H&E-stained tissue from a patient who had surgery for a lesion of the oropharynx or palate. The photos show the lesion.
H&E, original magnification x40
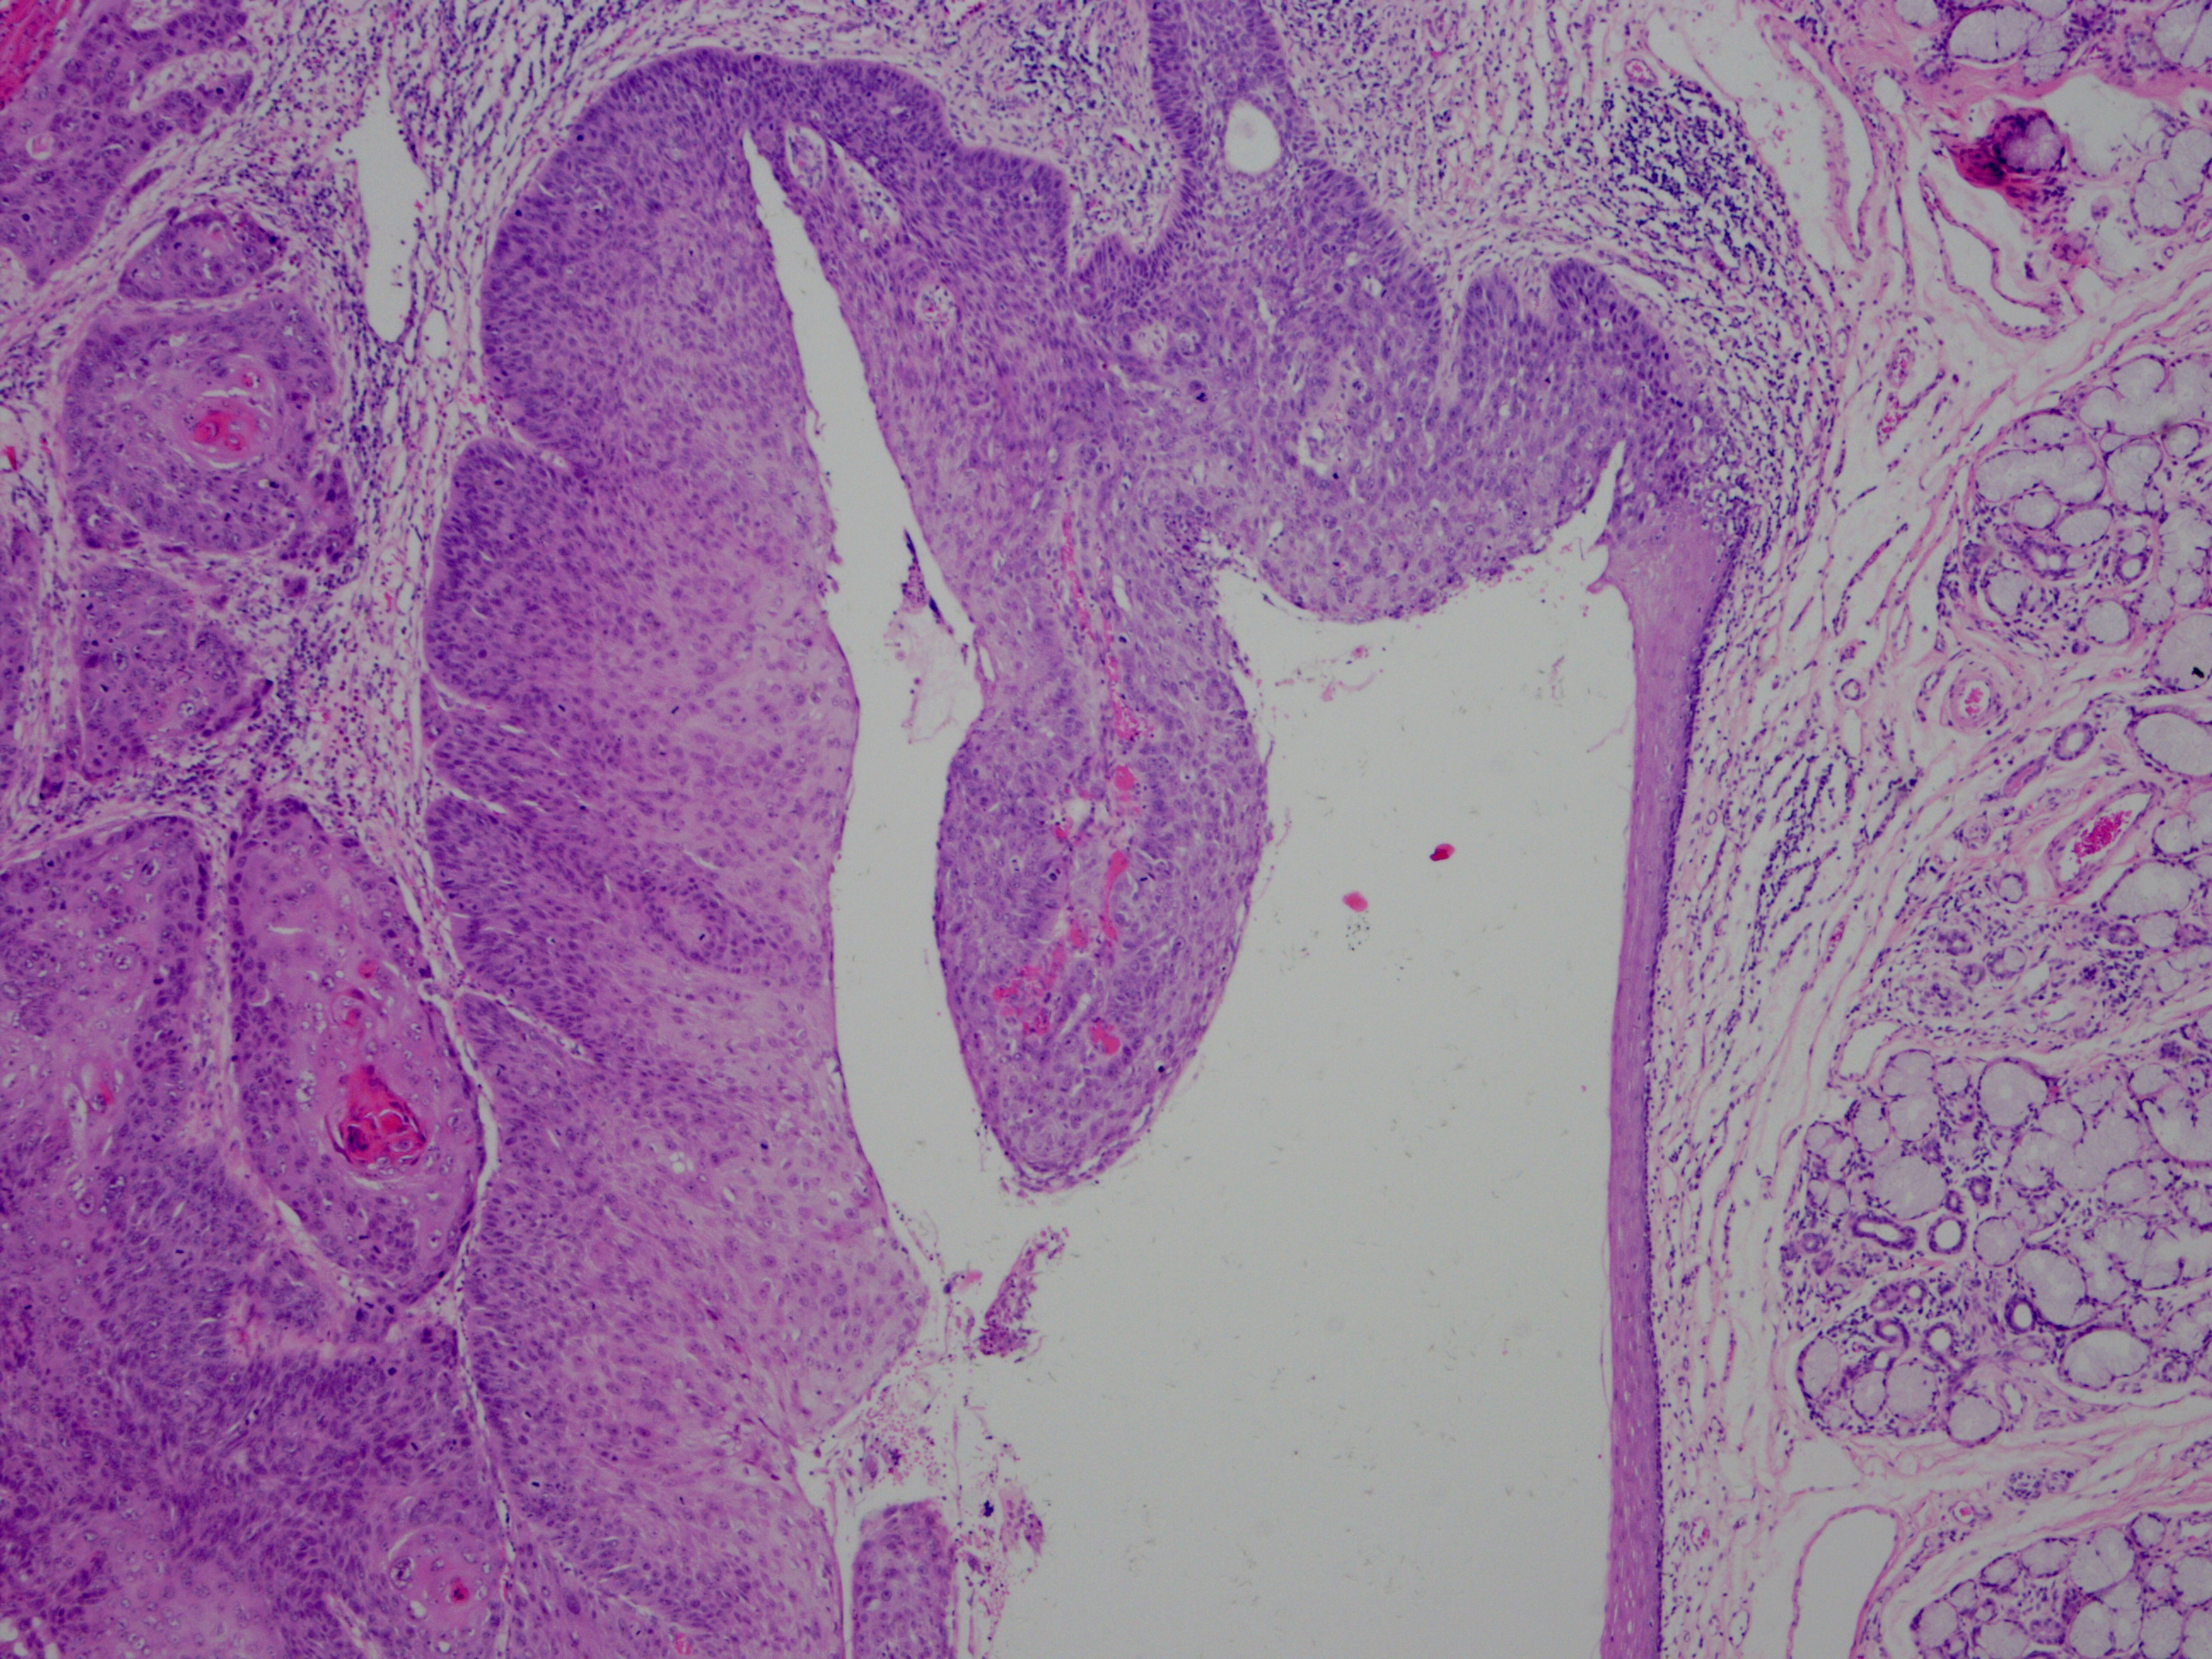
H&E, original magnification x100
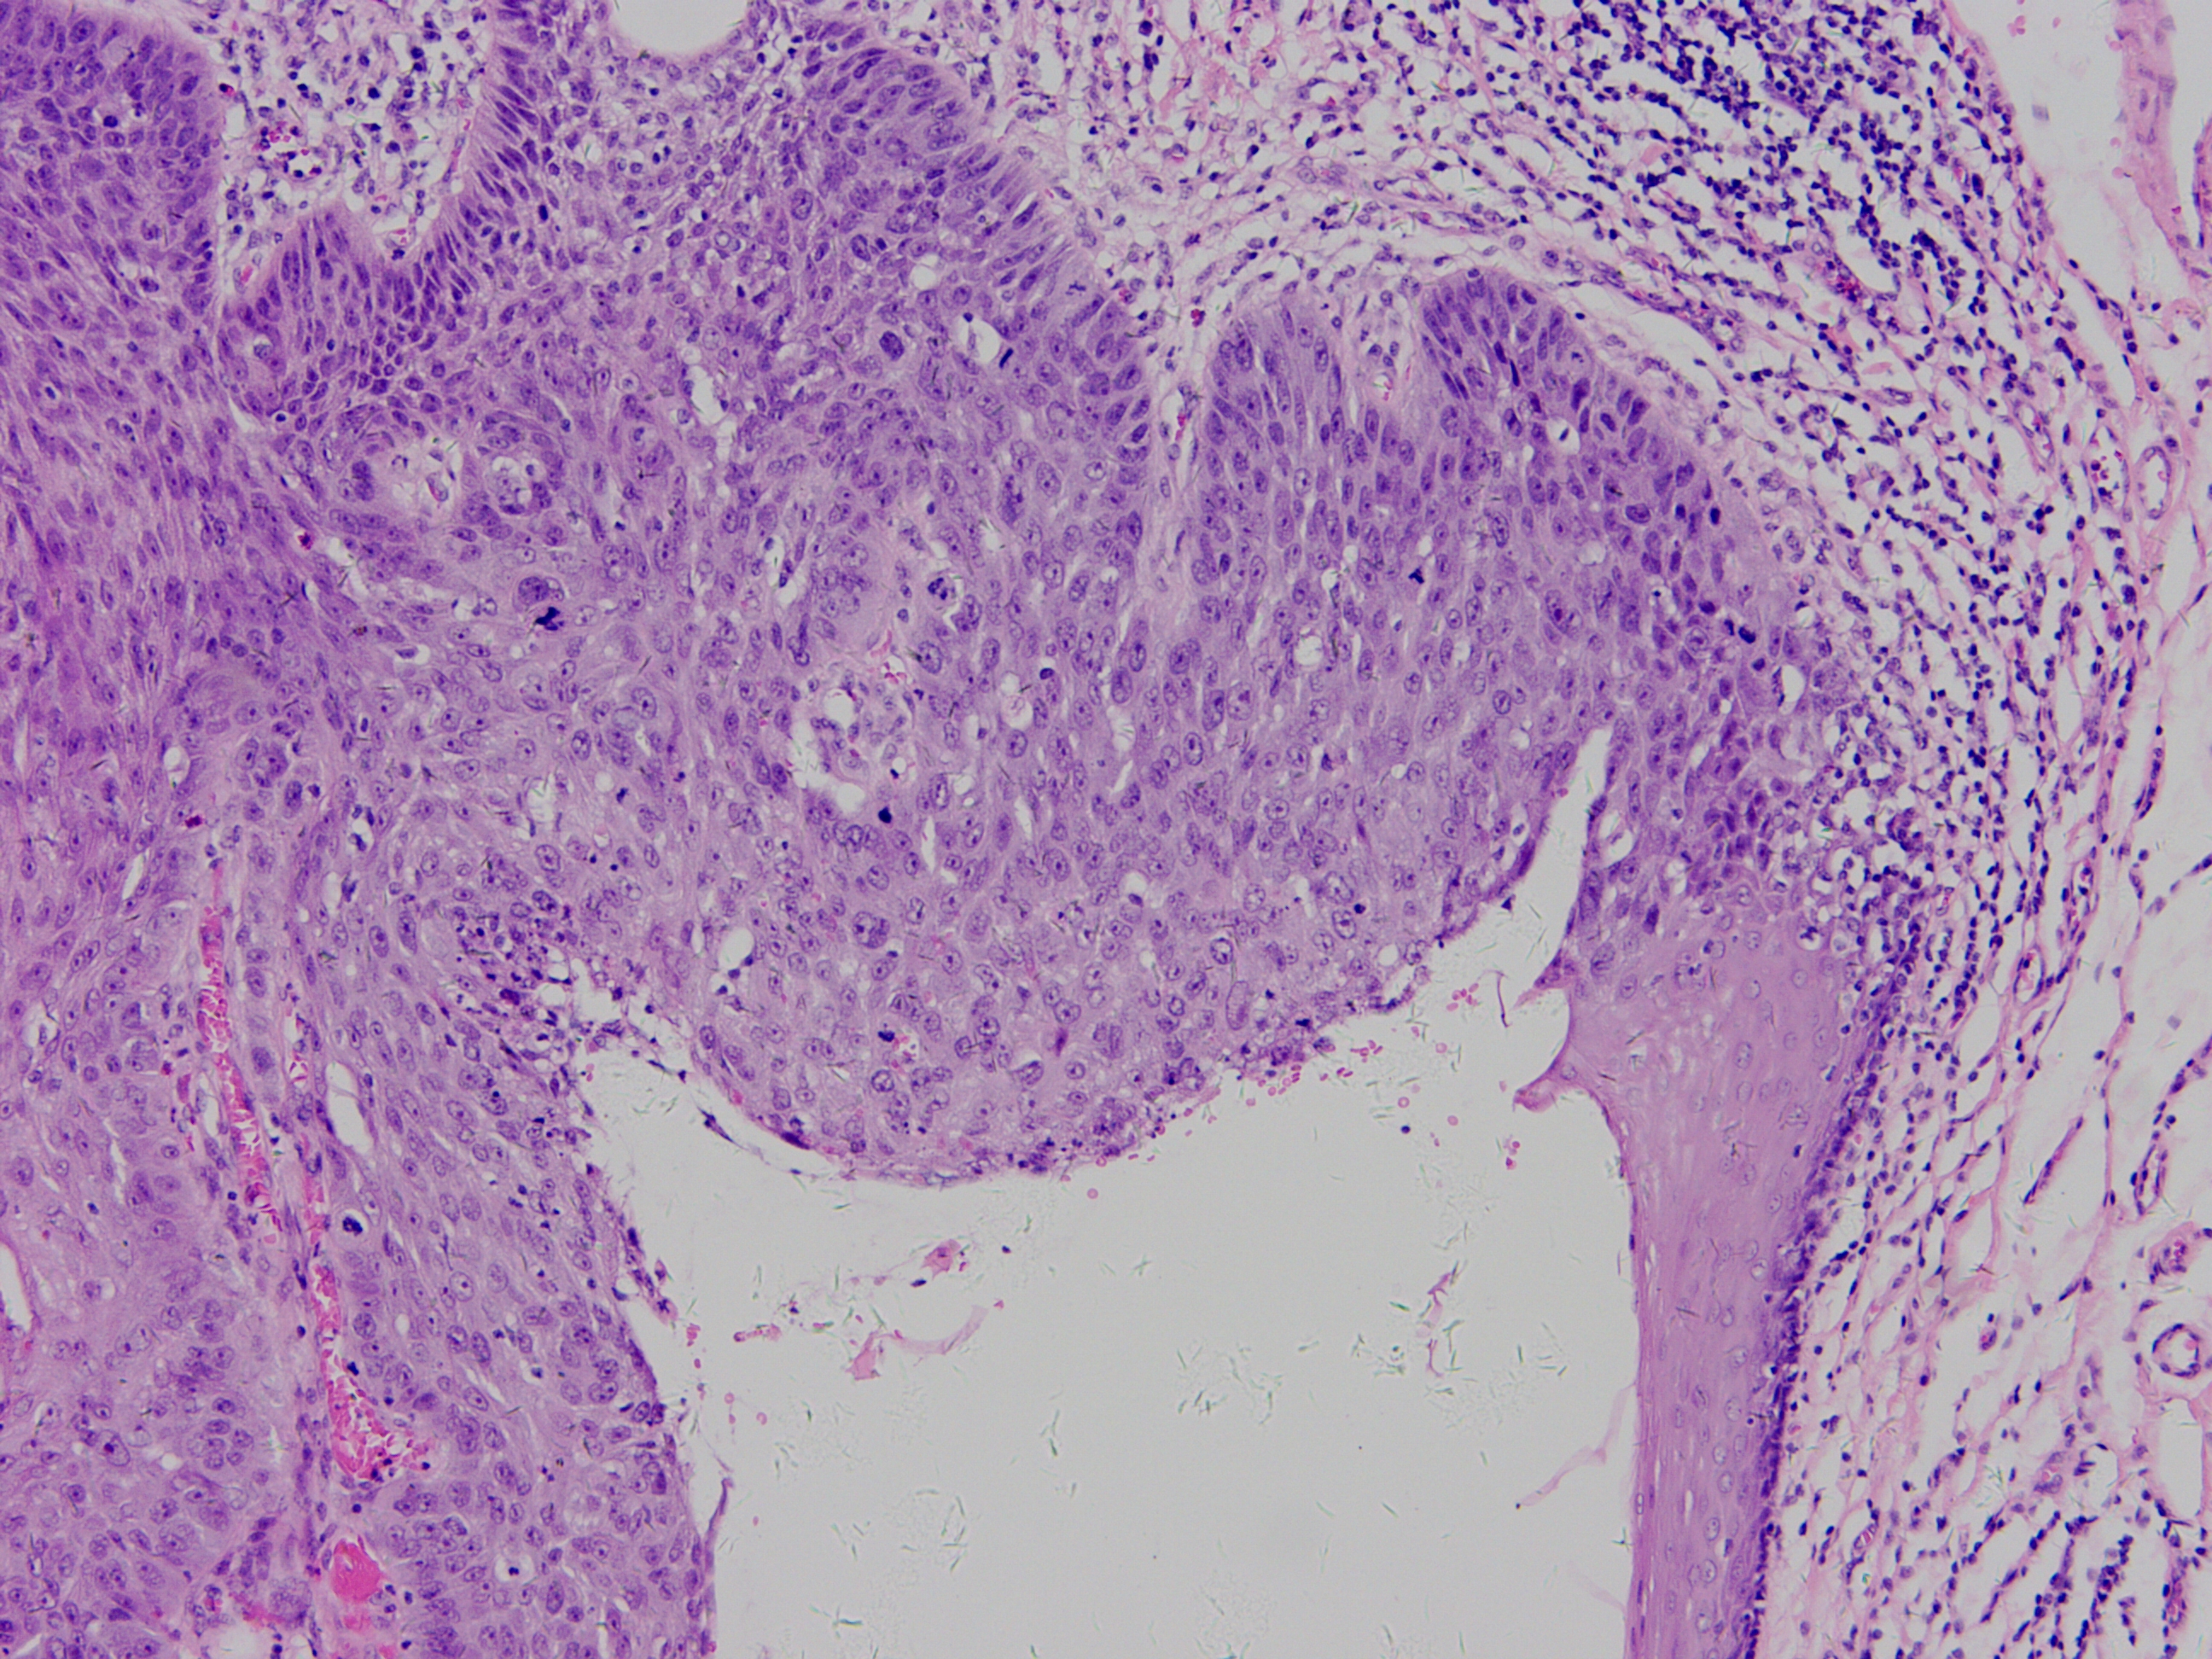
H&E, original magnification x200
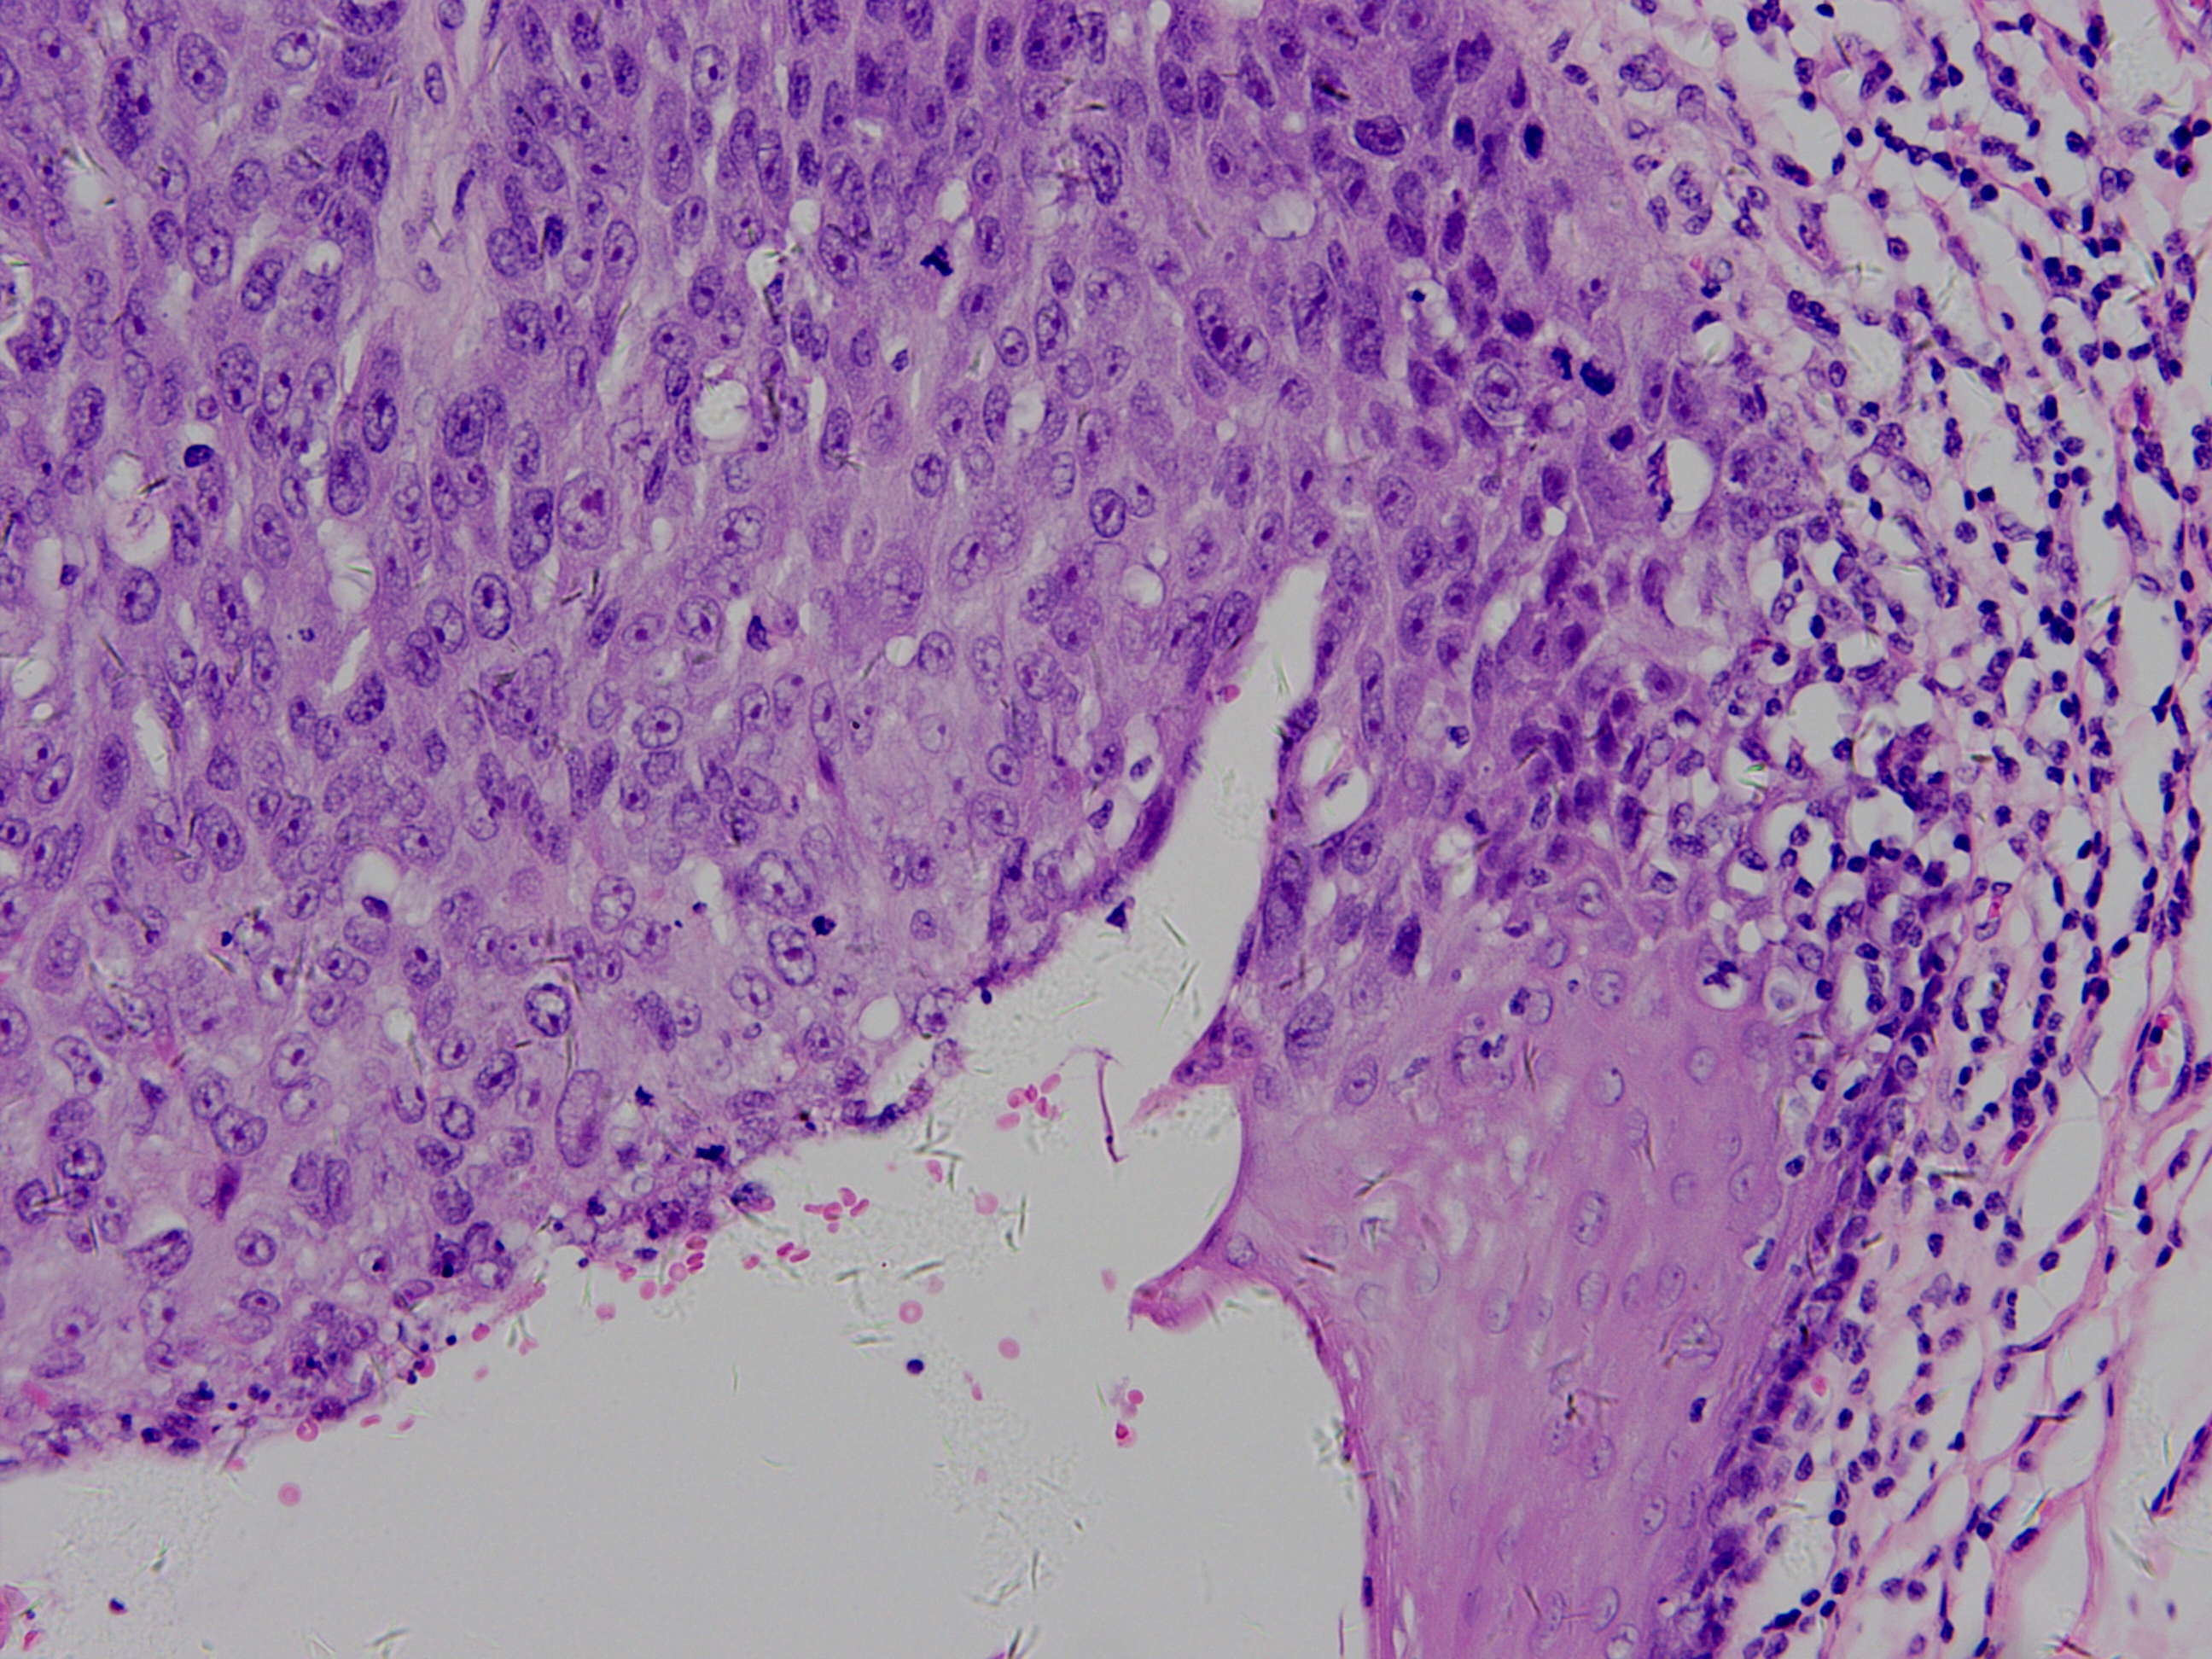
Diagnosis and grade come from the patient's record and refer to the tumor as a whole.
The patient's tumor was reported as moderately differentiated squamous cell carcinoma of the oropharynx or palate.